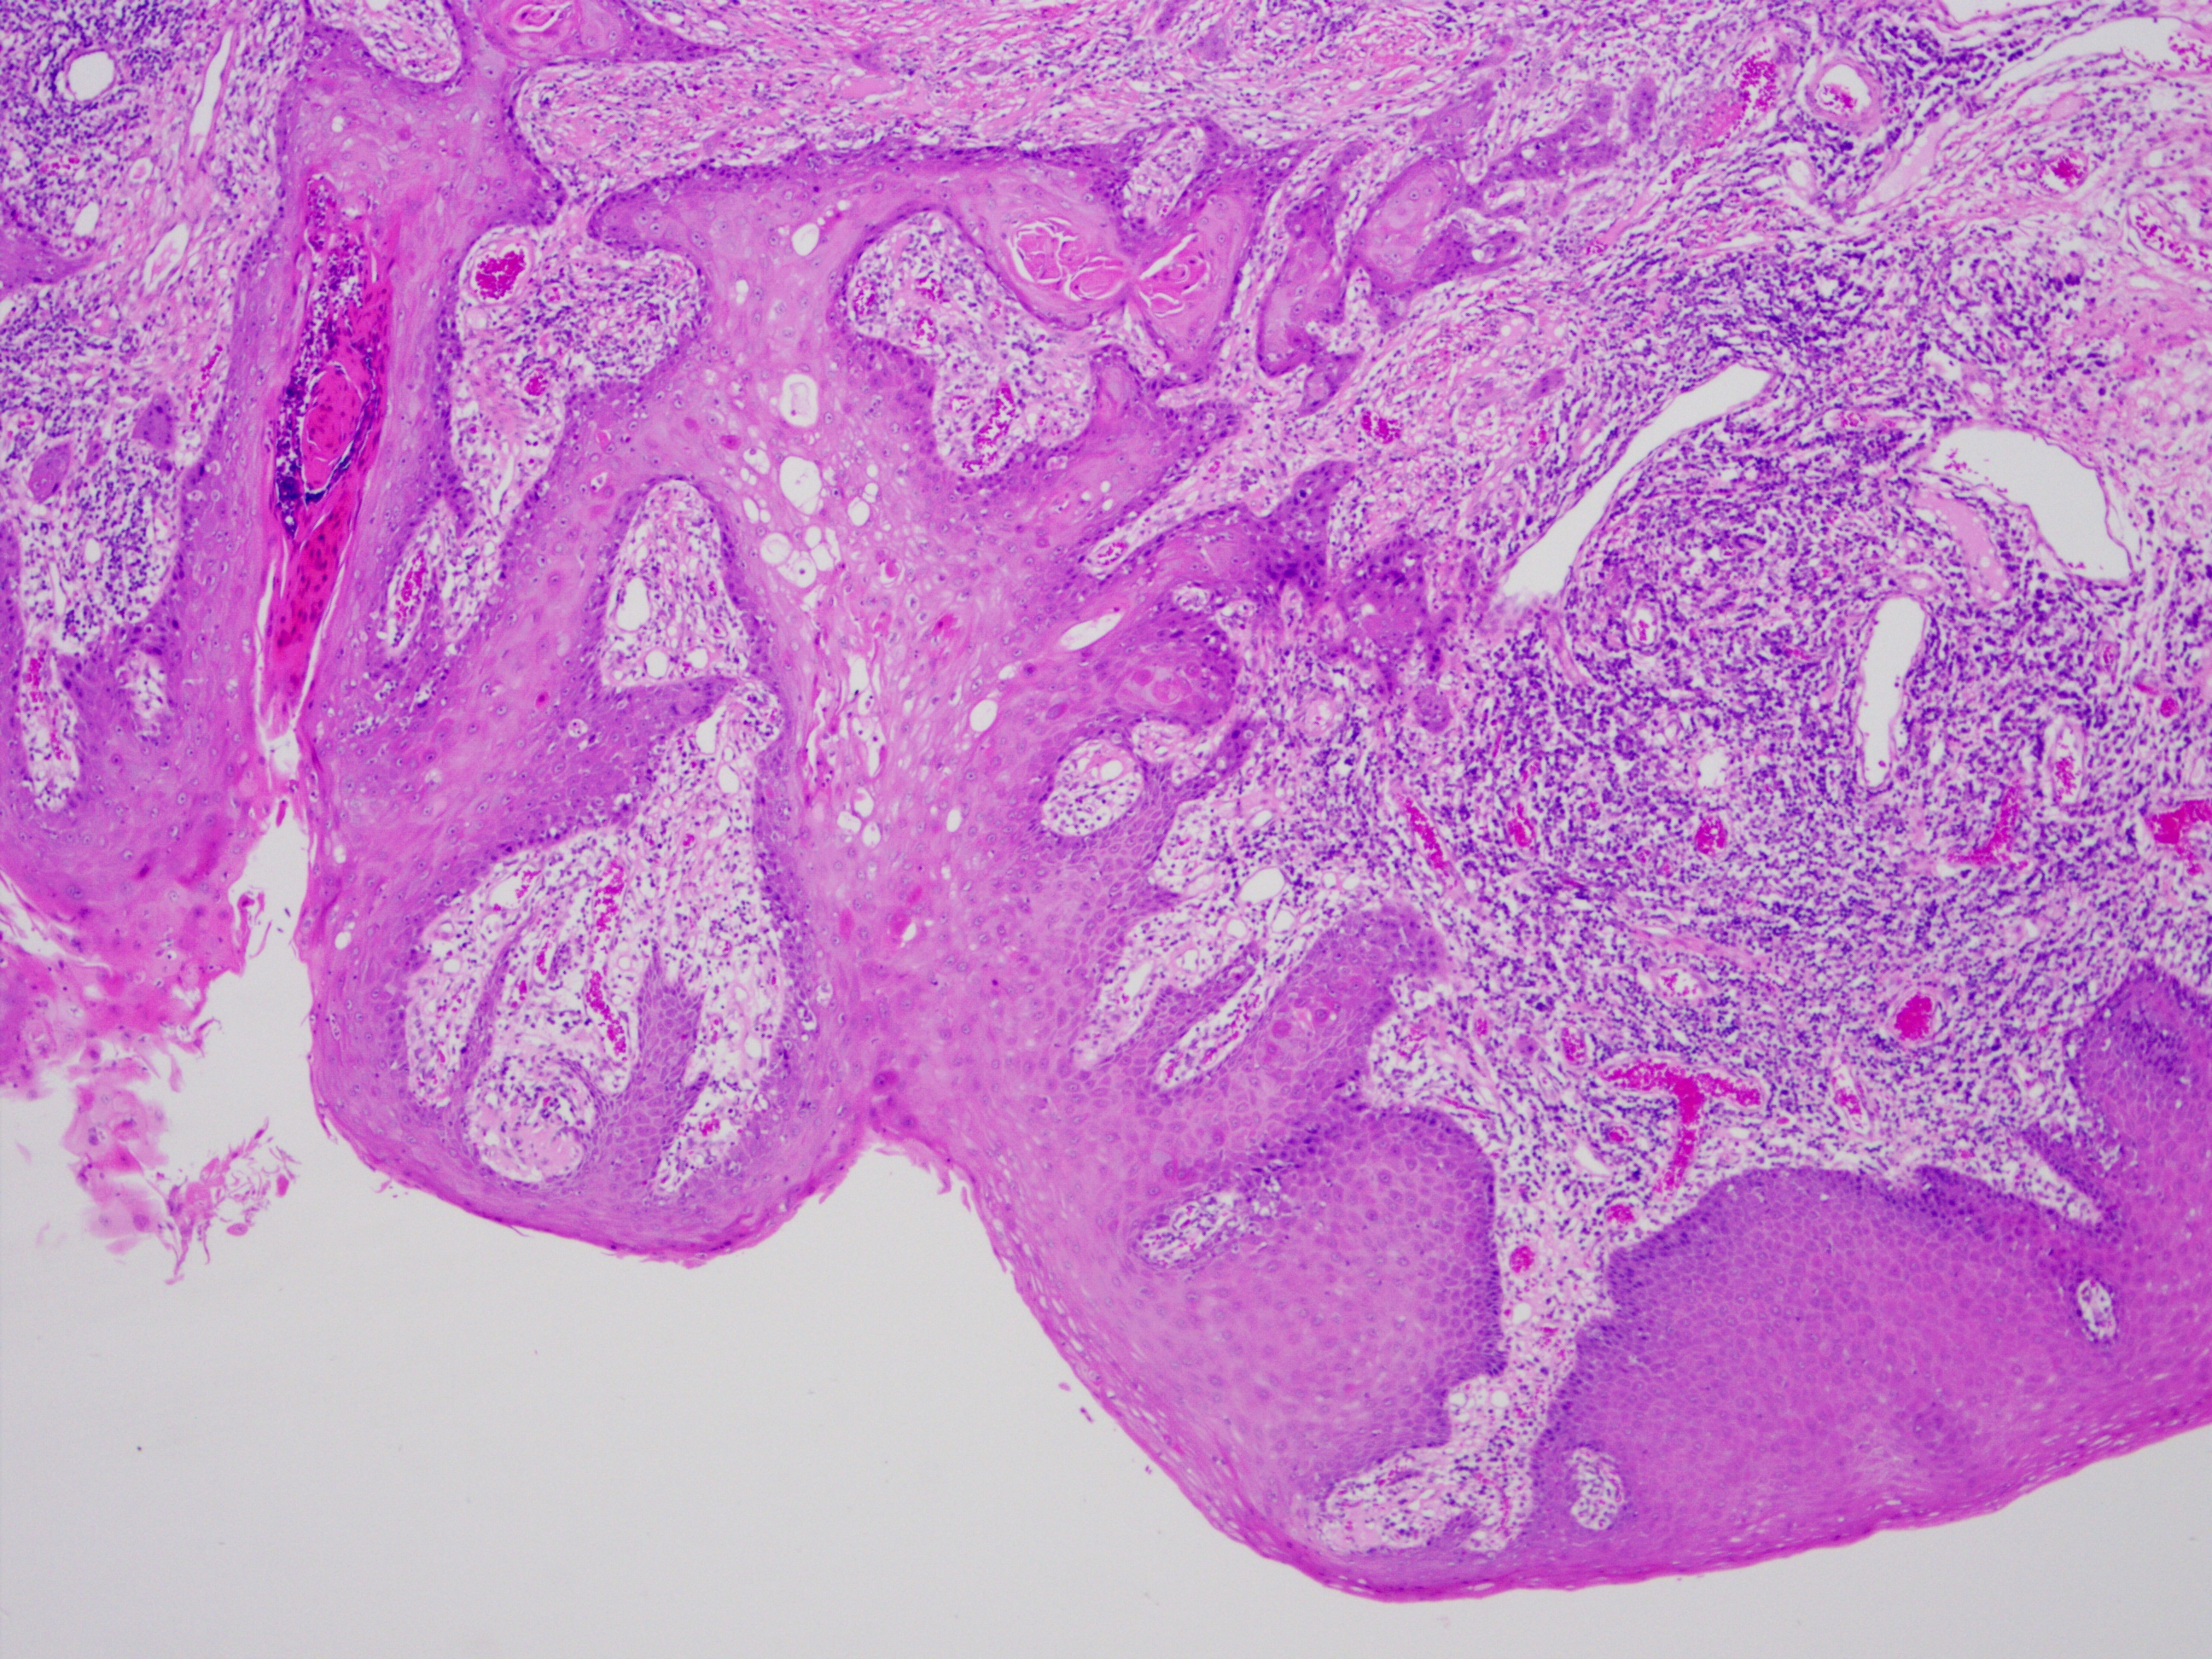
Image 1: H&E stain, 4x objective.
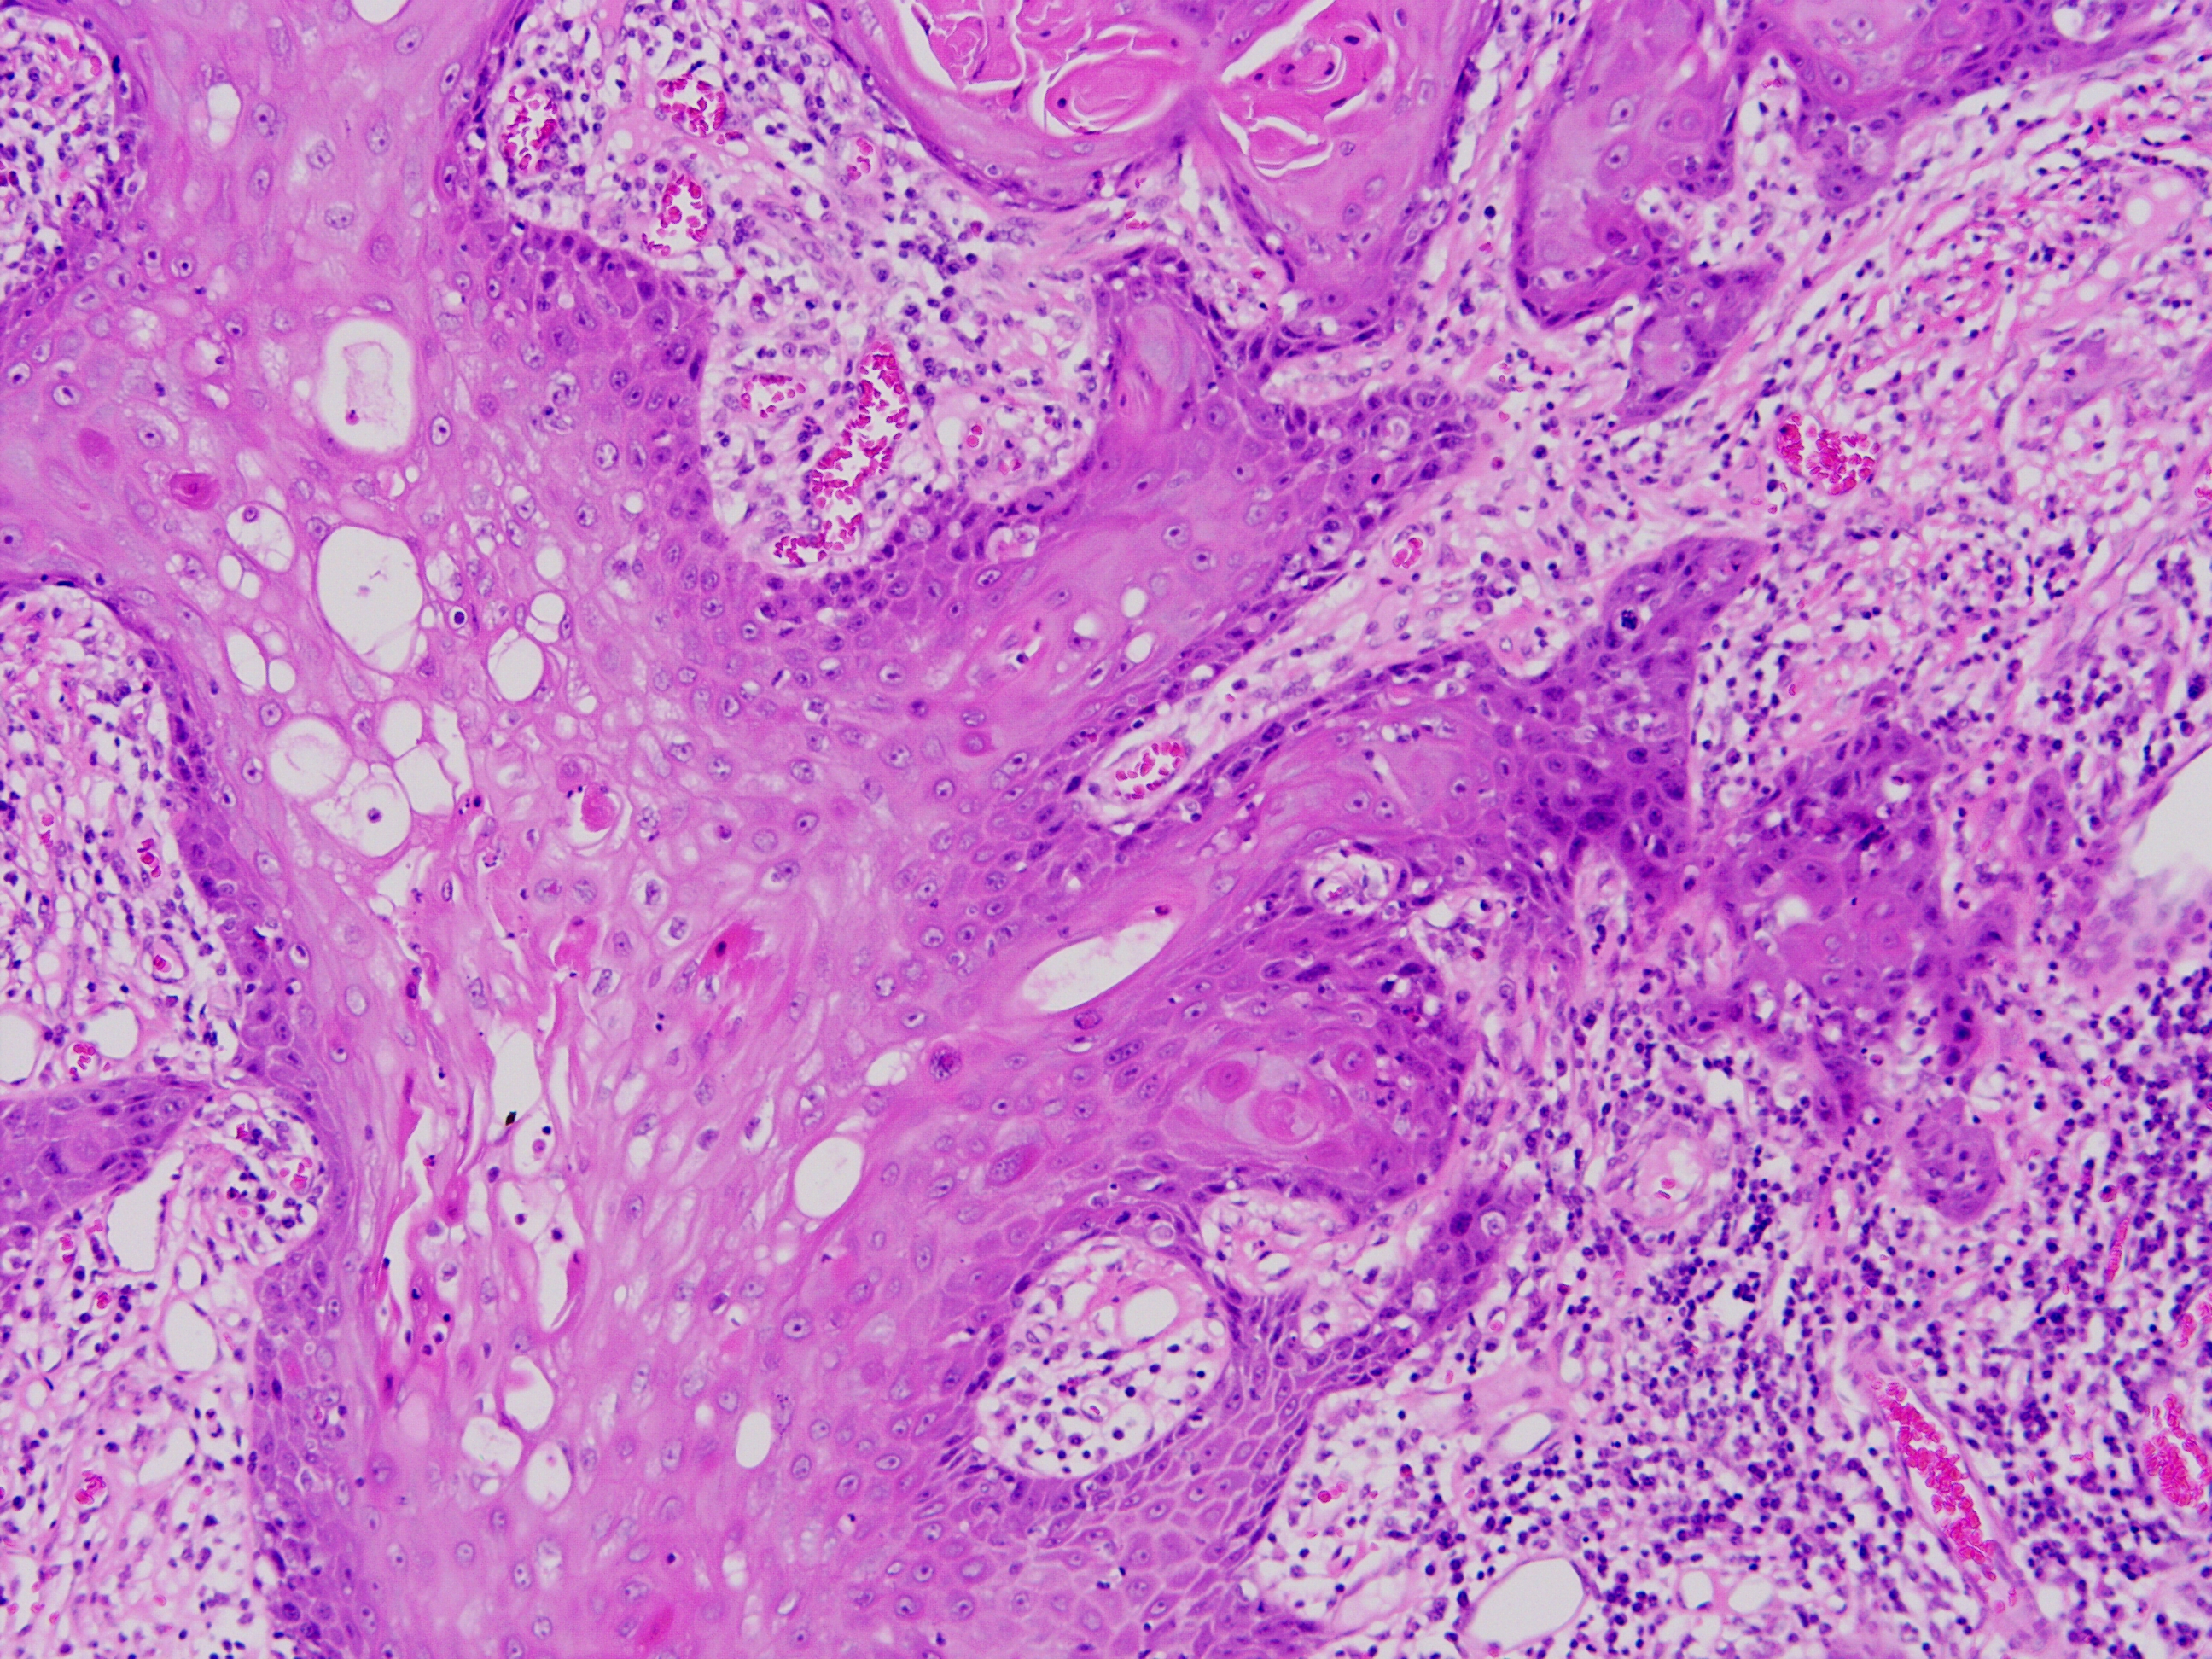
Image 2: H&E stain, 10x objective.
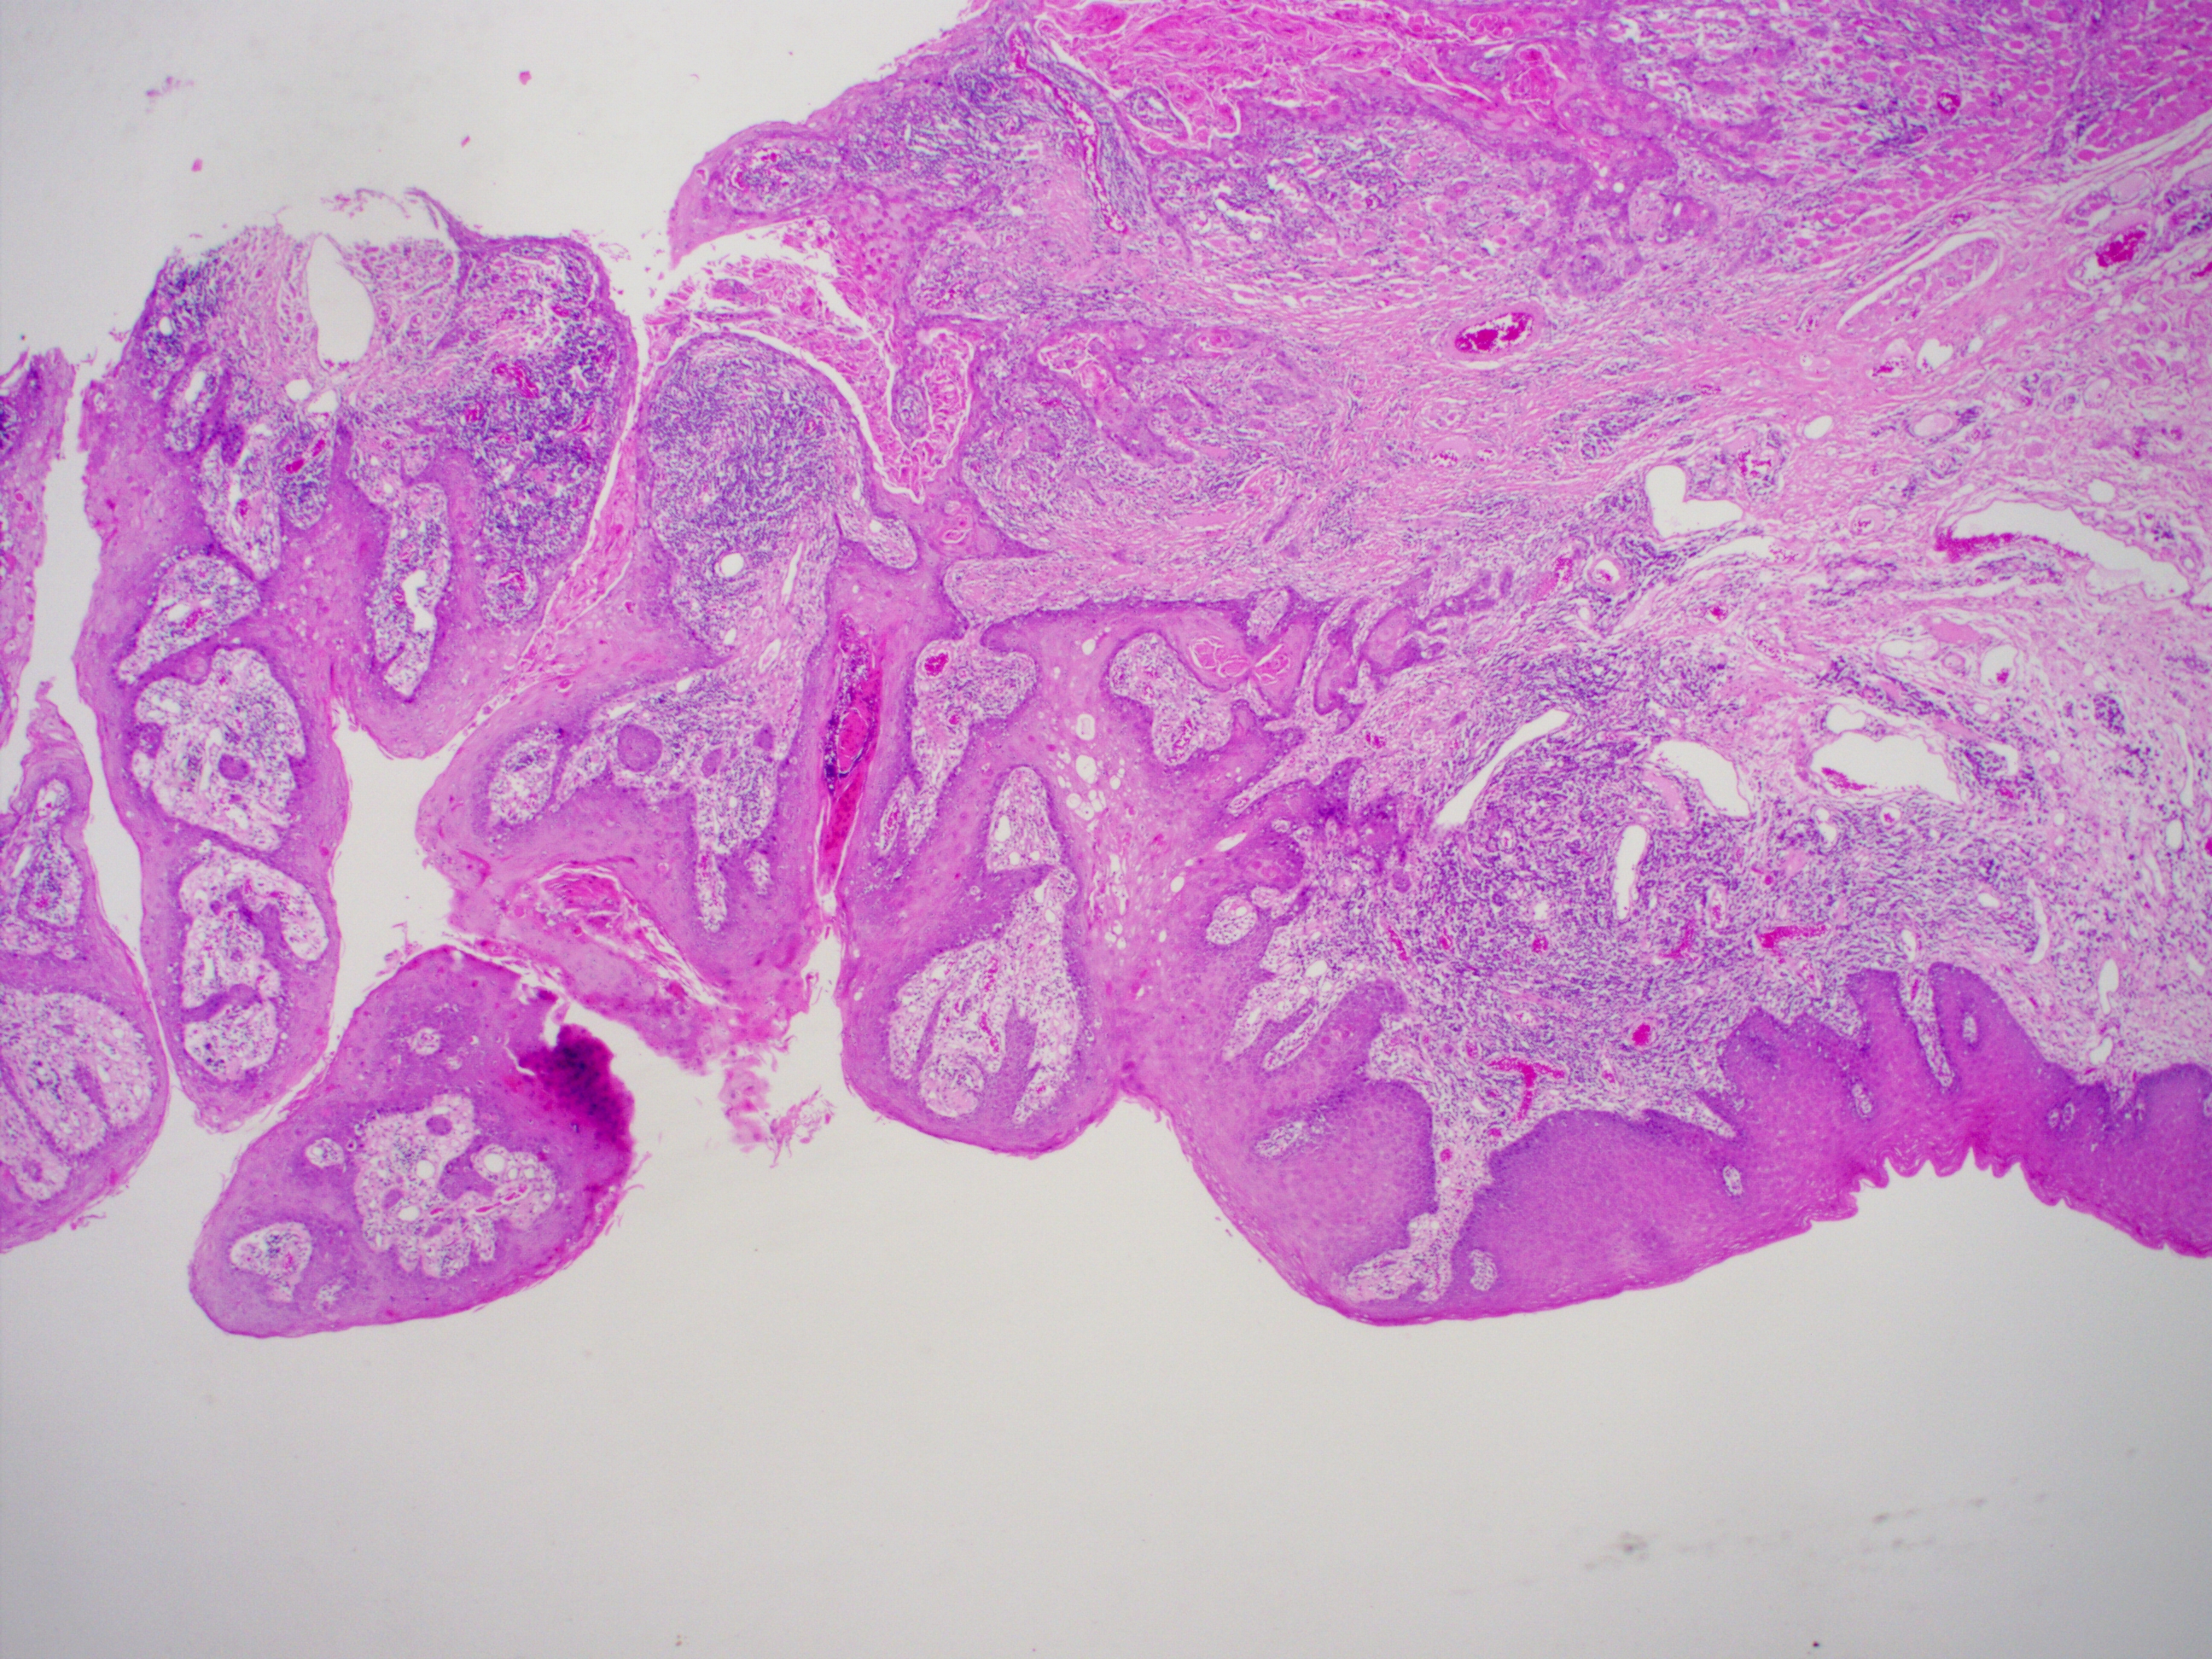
Image 3: H&E stain, 2x objective.
Three microscope photos: a lesion removed from the inner cheek, stained with H&E, showing the tumor.
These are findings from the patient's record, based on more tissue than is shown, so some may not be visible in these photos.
Diagnosis: oral squamous cell carcinoma
Differentiation: moderately differentiated
Vascular invasion: none recorded
Perineural invasion: none recorded
Lymph node metastasis: none recorded
Surgical margin: negative